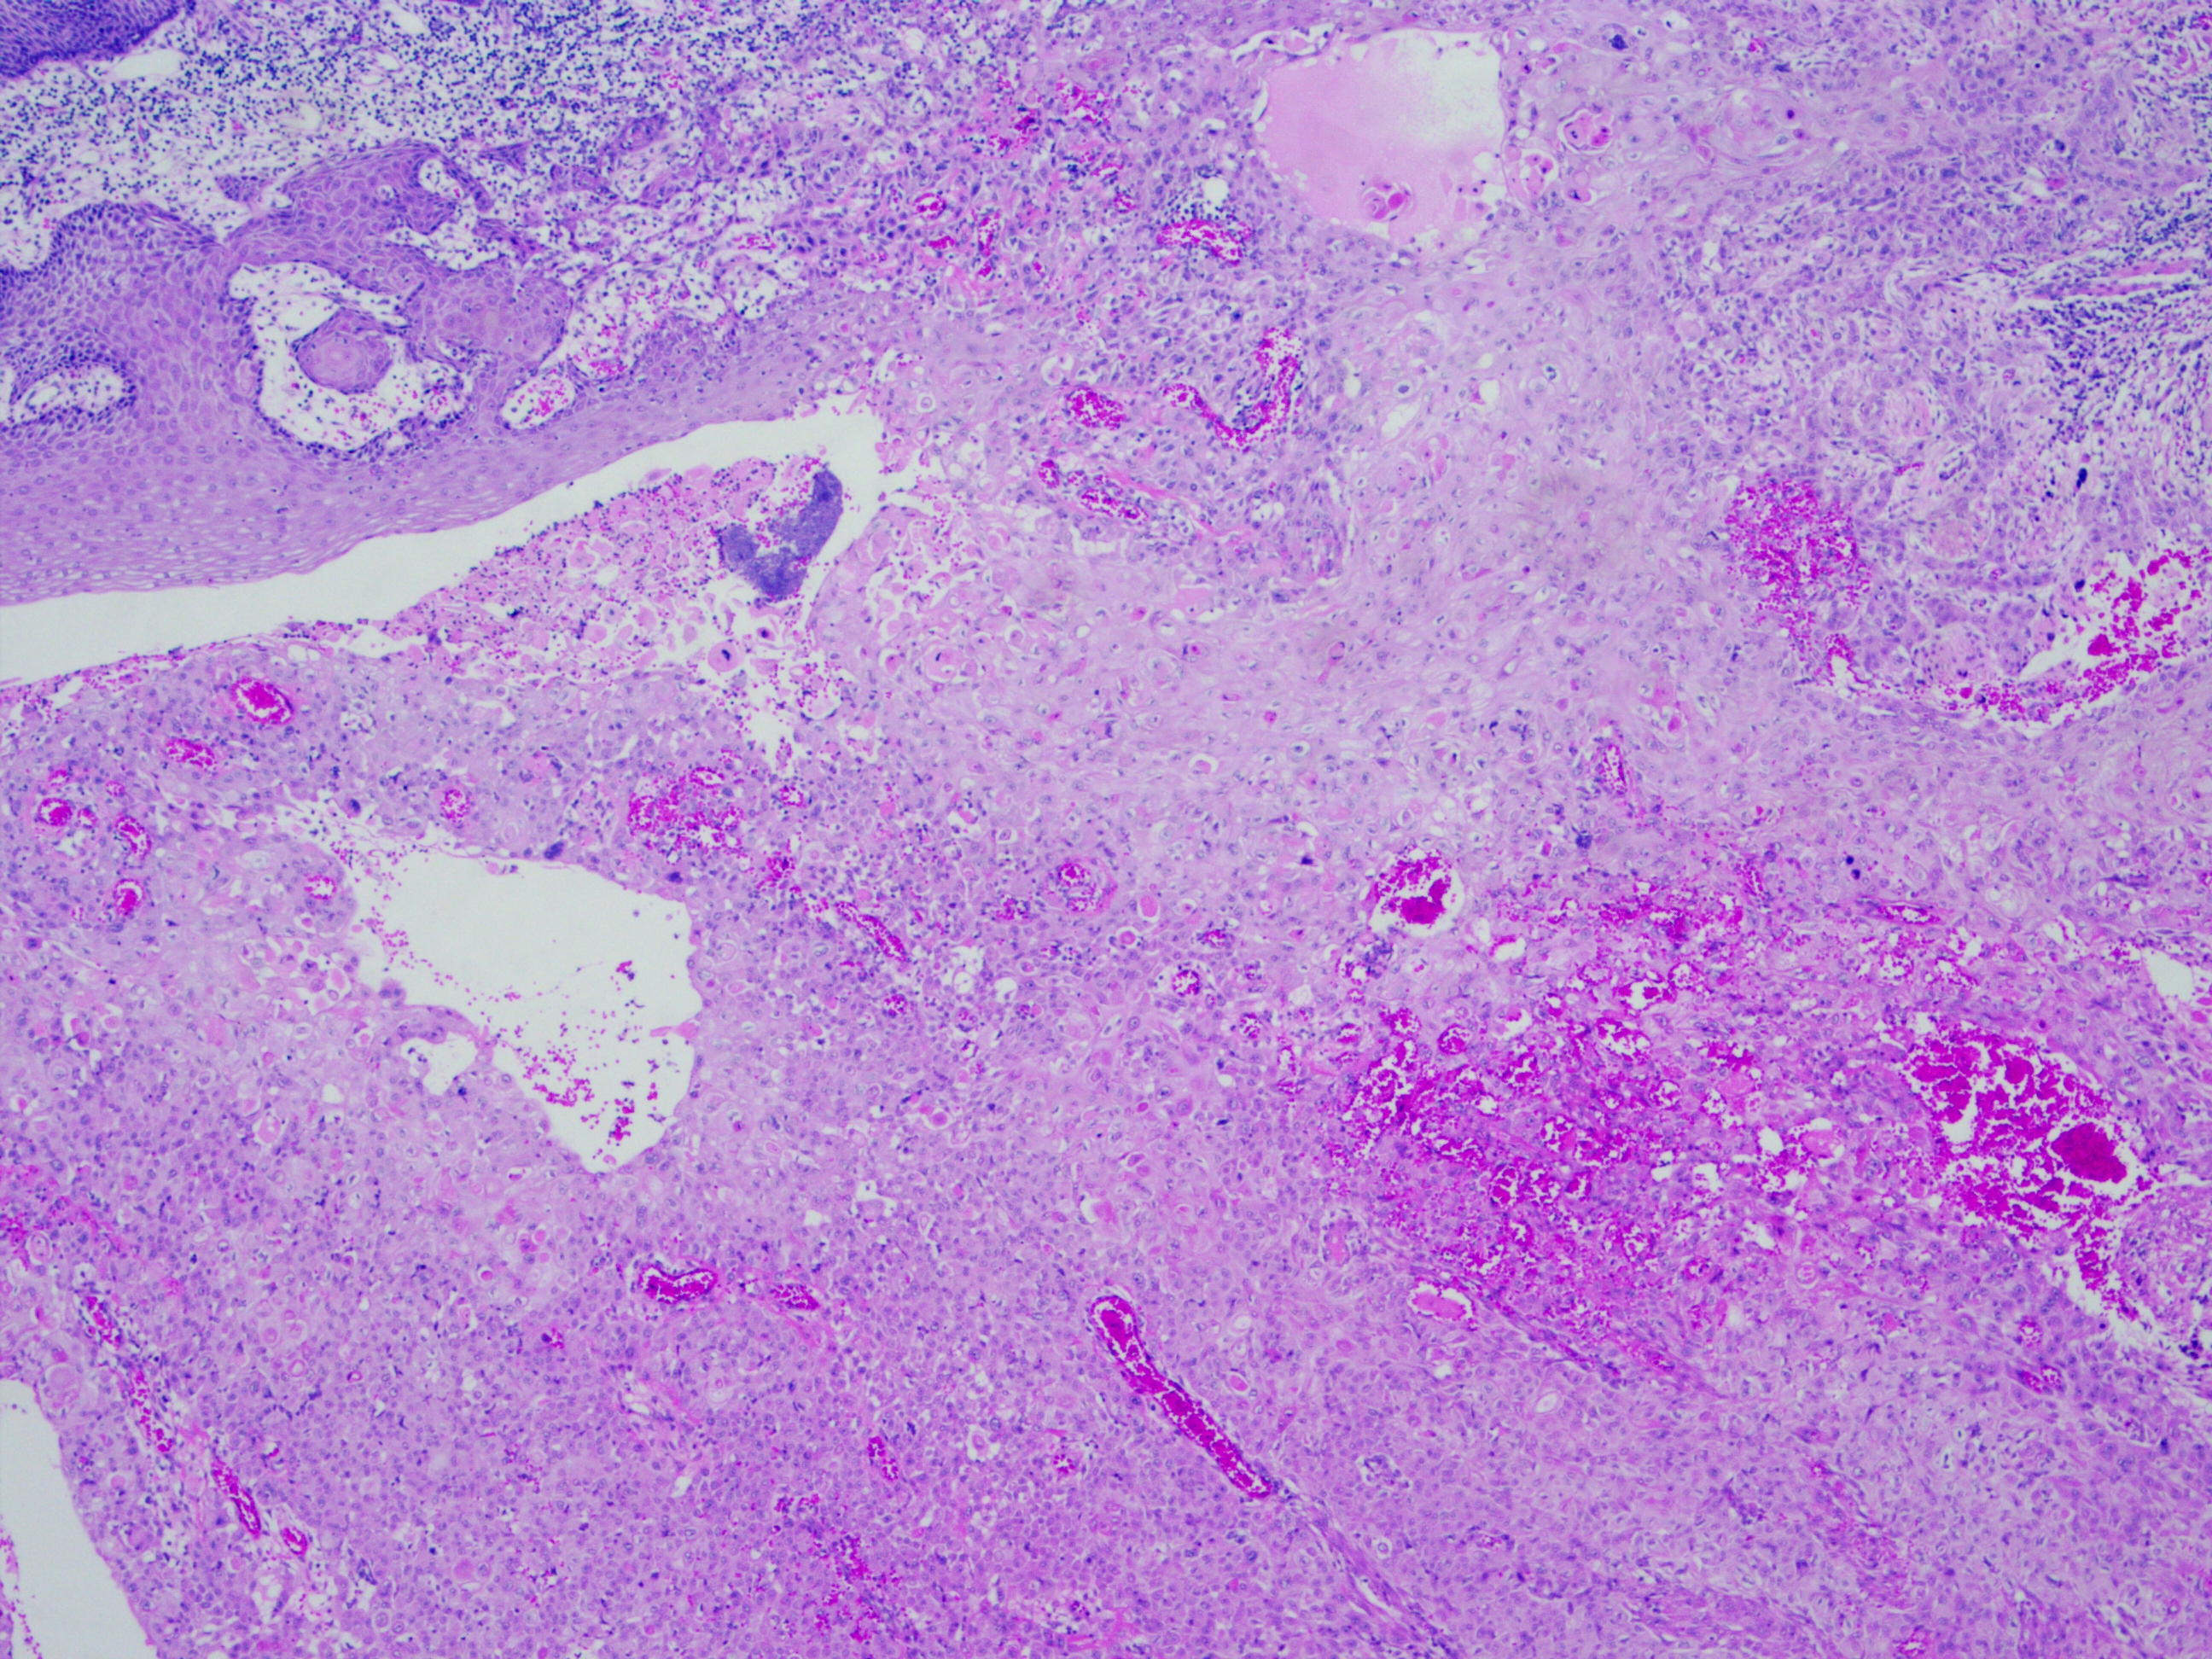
Figure 1. H&E, 4× objective.
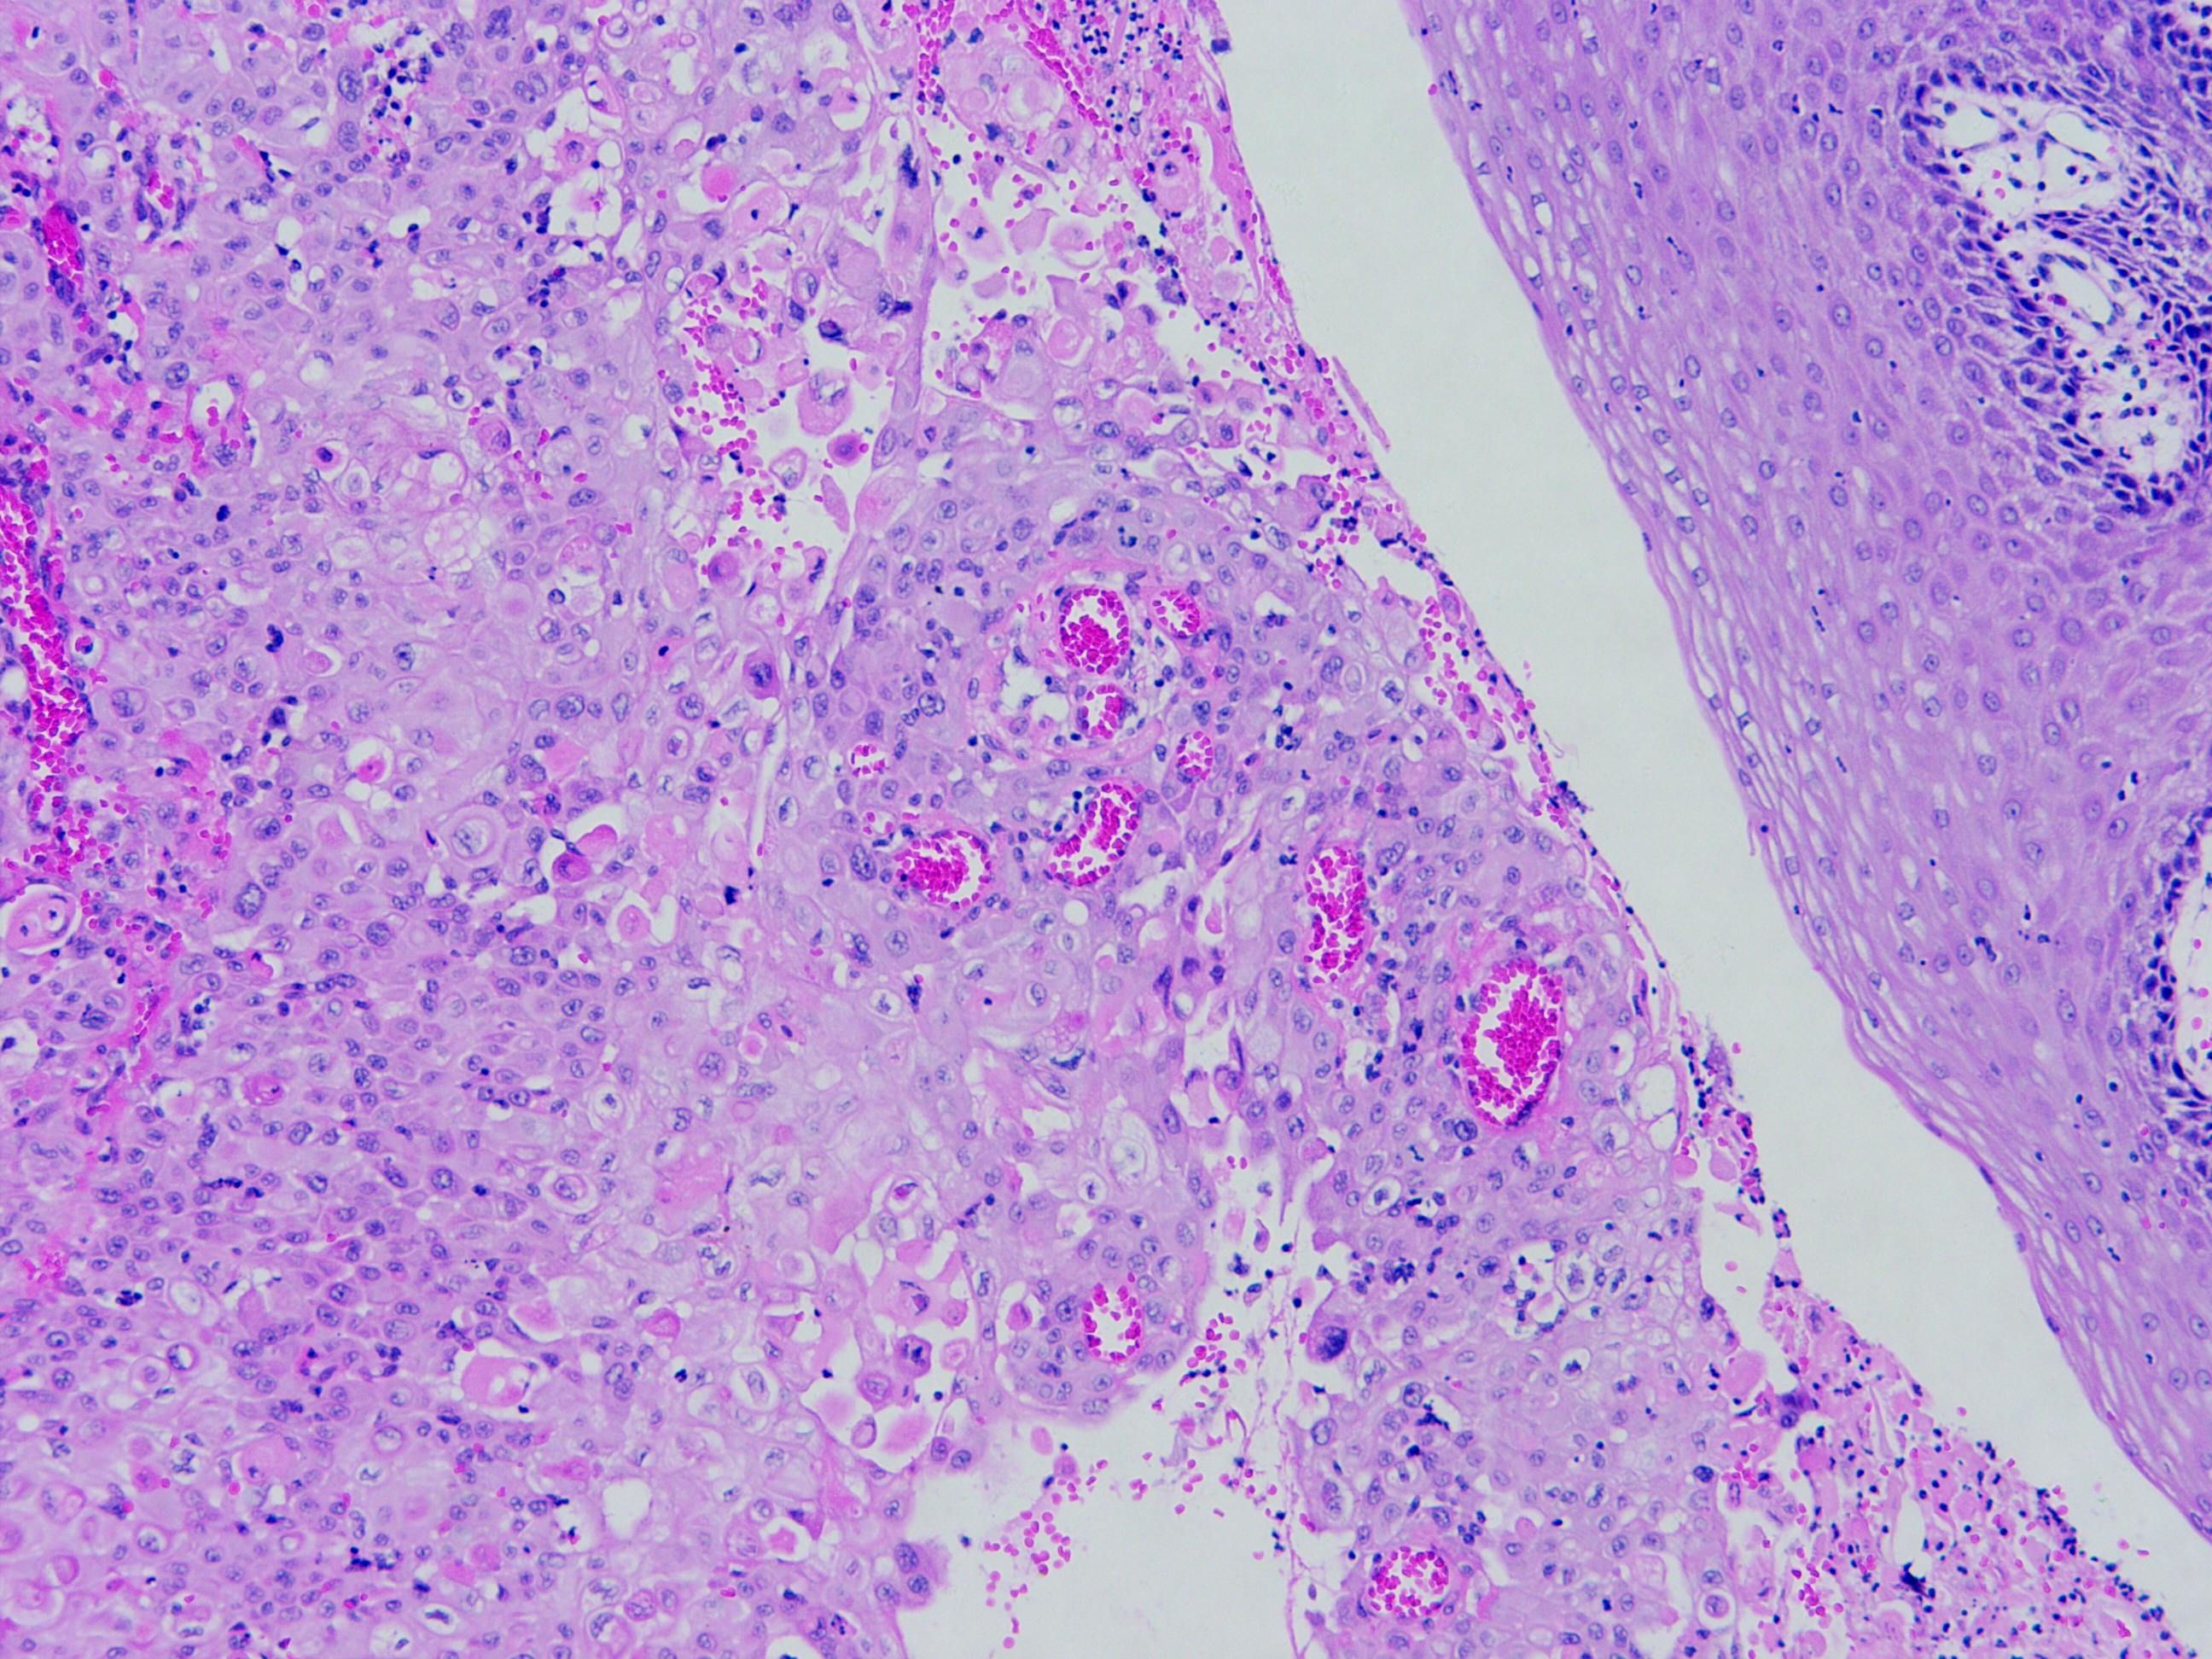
Figure 2. H&E, 10× objective.
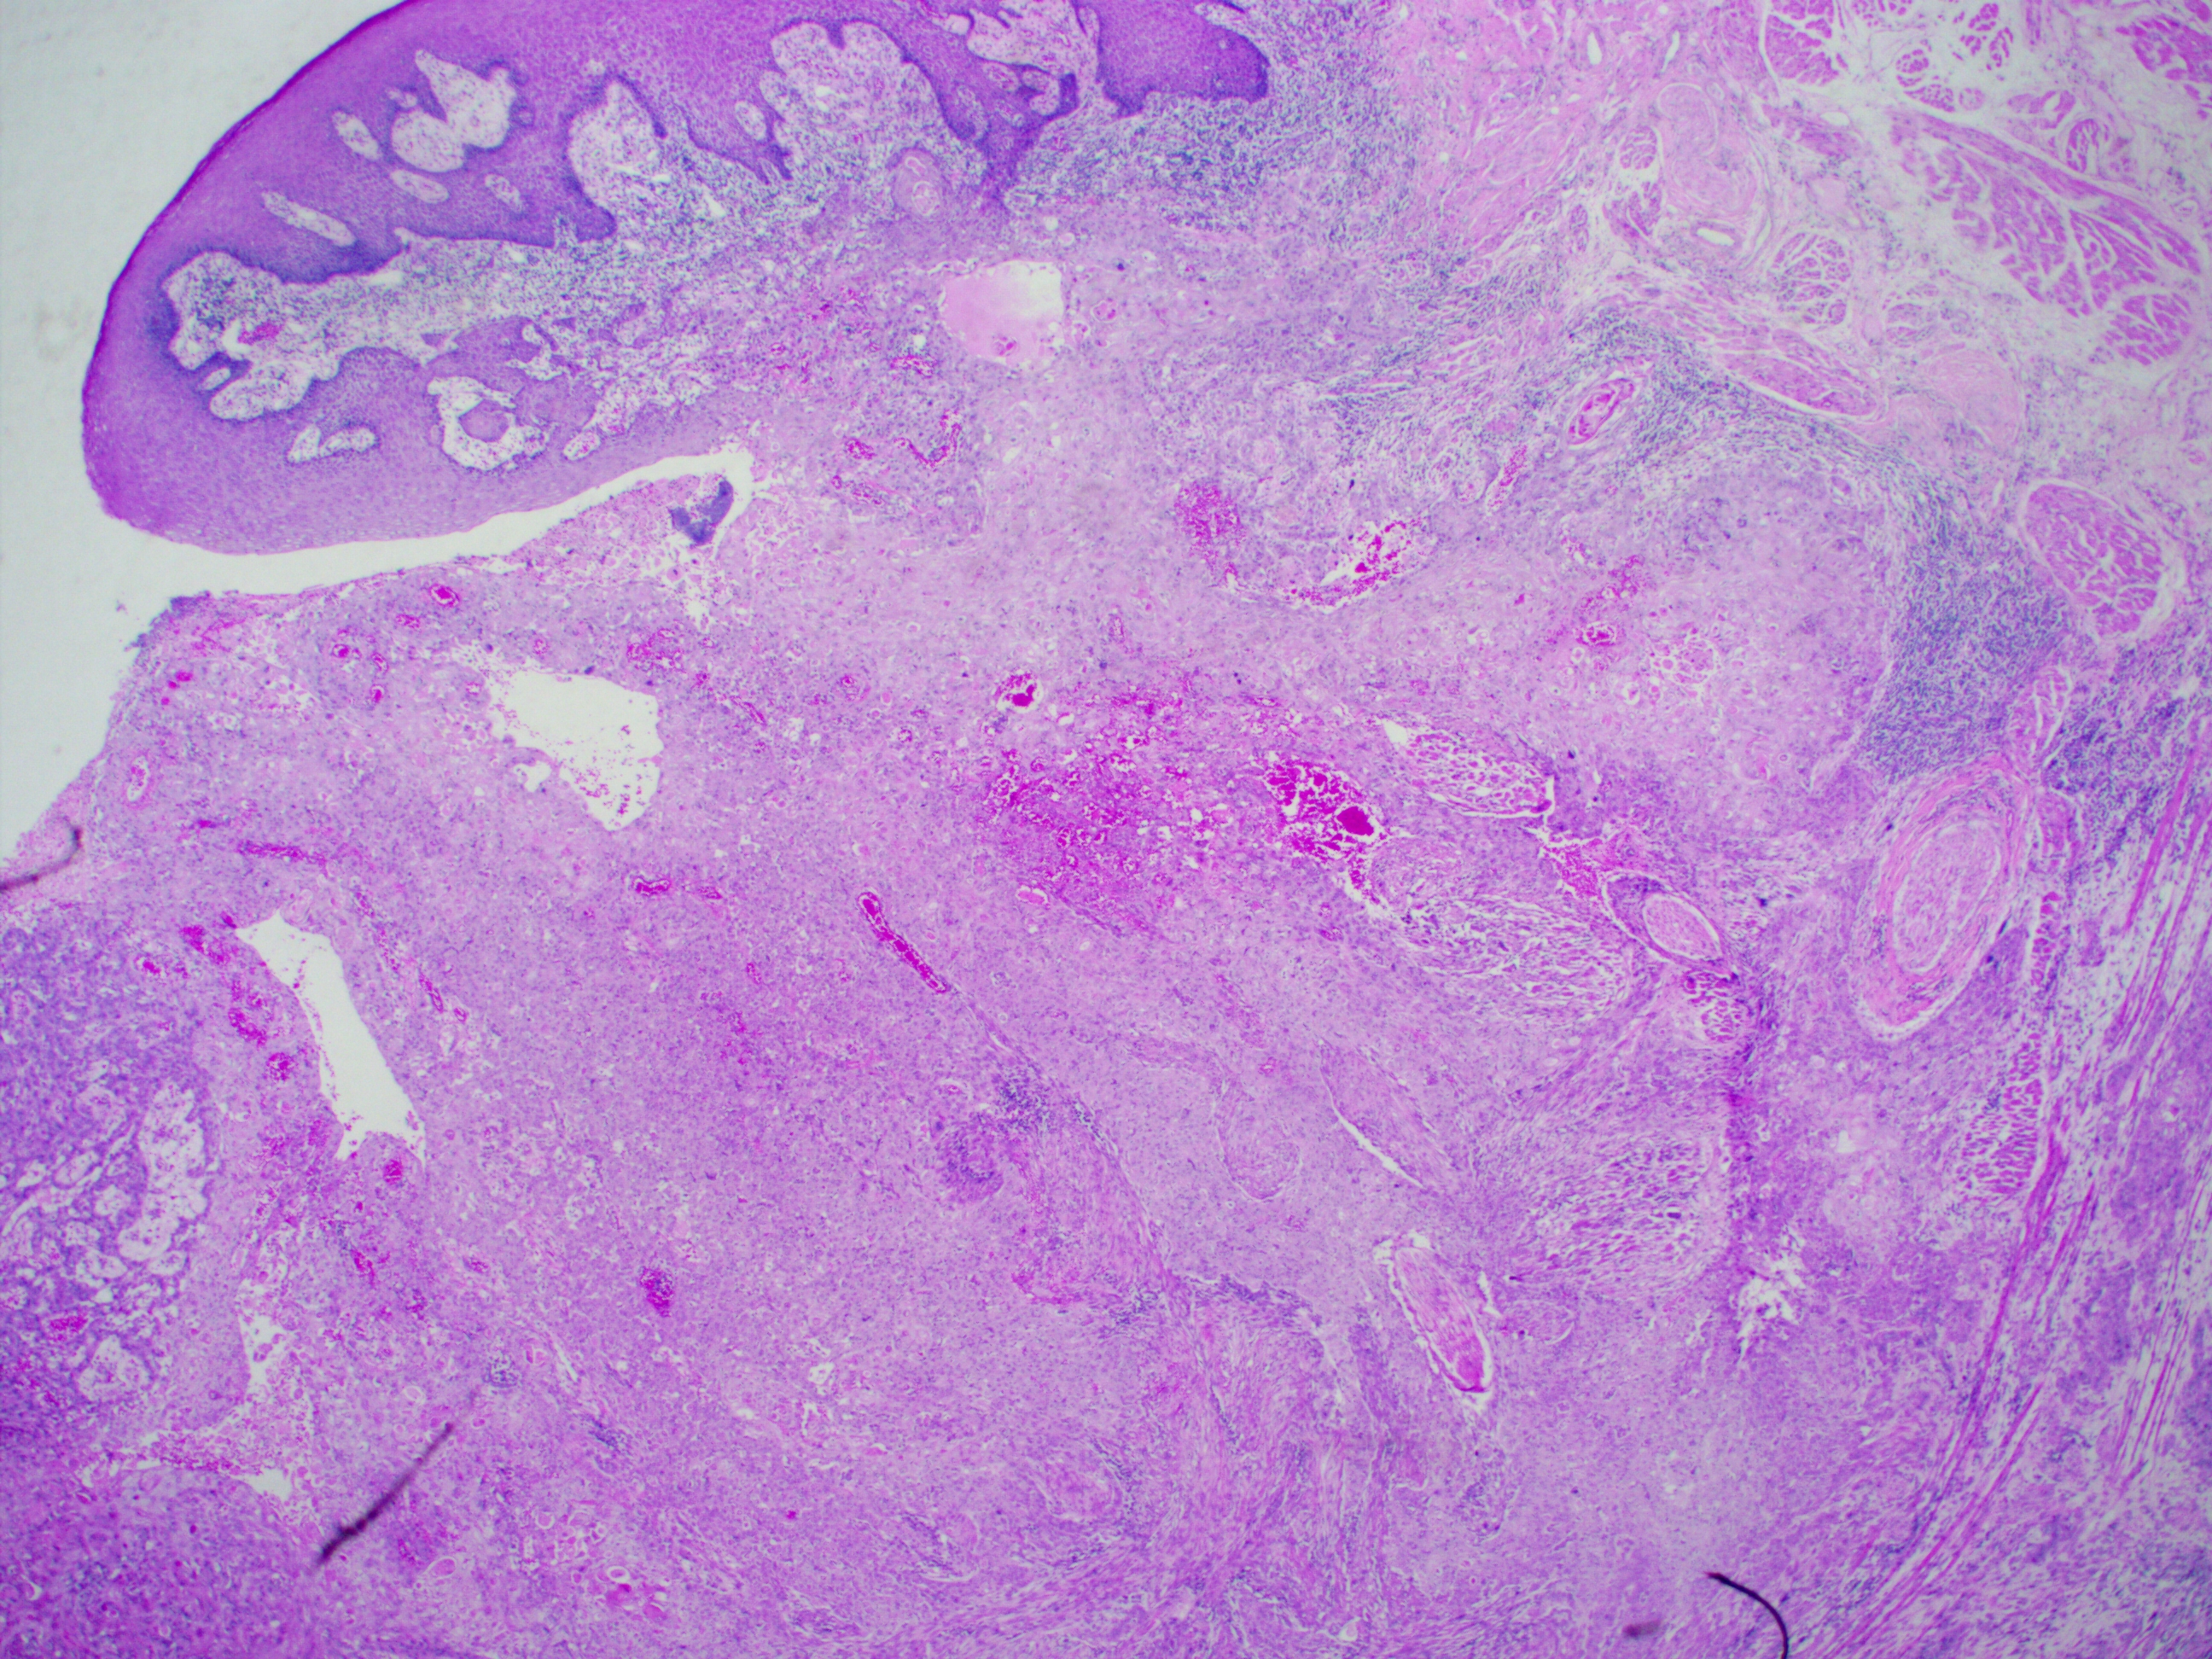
Figure 3. H&E, 2× objective.
Formalin-fixed, paraffin-embedded tissue from the tongue, stained with H&E; three views of one area from the tumor.
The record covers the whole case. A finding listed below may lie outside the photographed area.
The patient's tumor was reported as moderately differentiated oral squamous cell carcinoma. The record does not list vascular invasion, perineural invasion or regional lymph node metastasis. The surgical margin was recorded as clear of tumor.